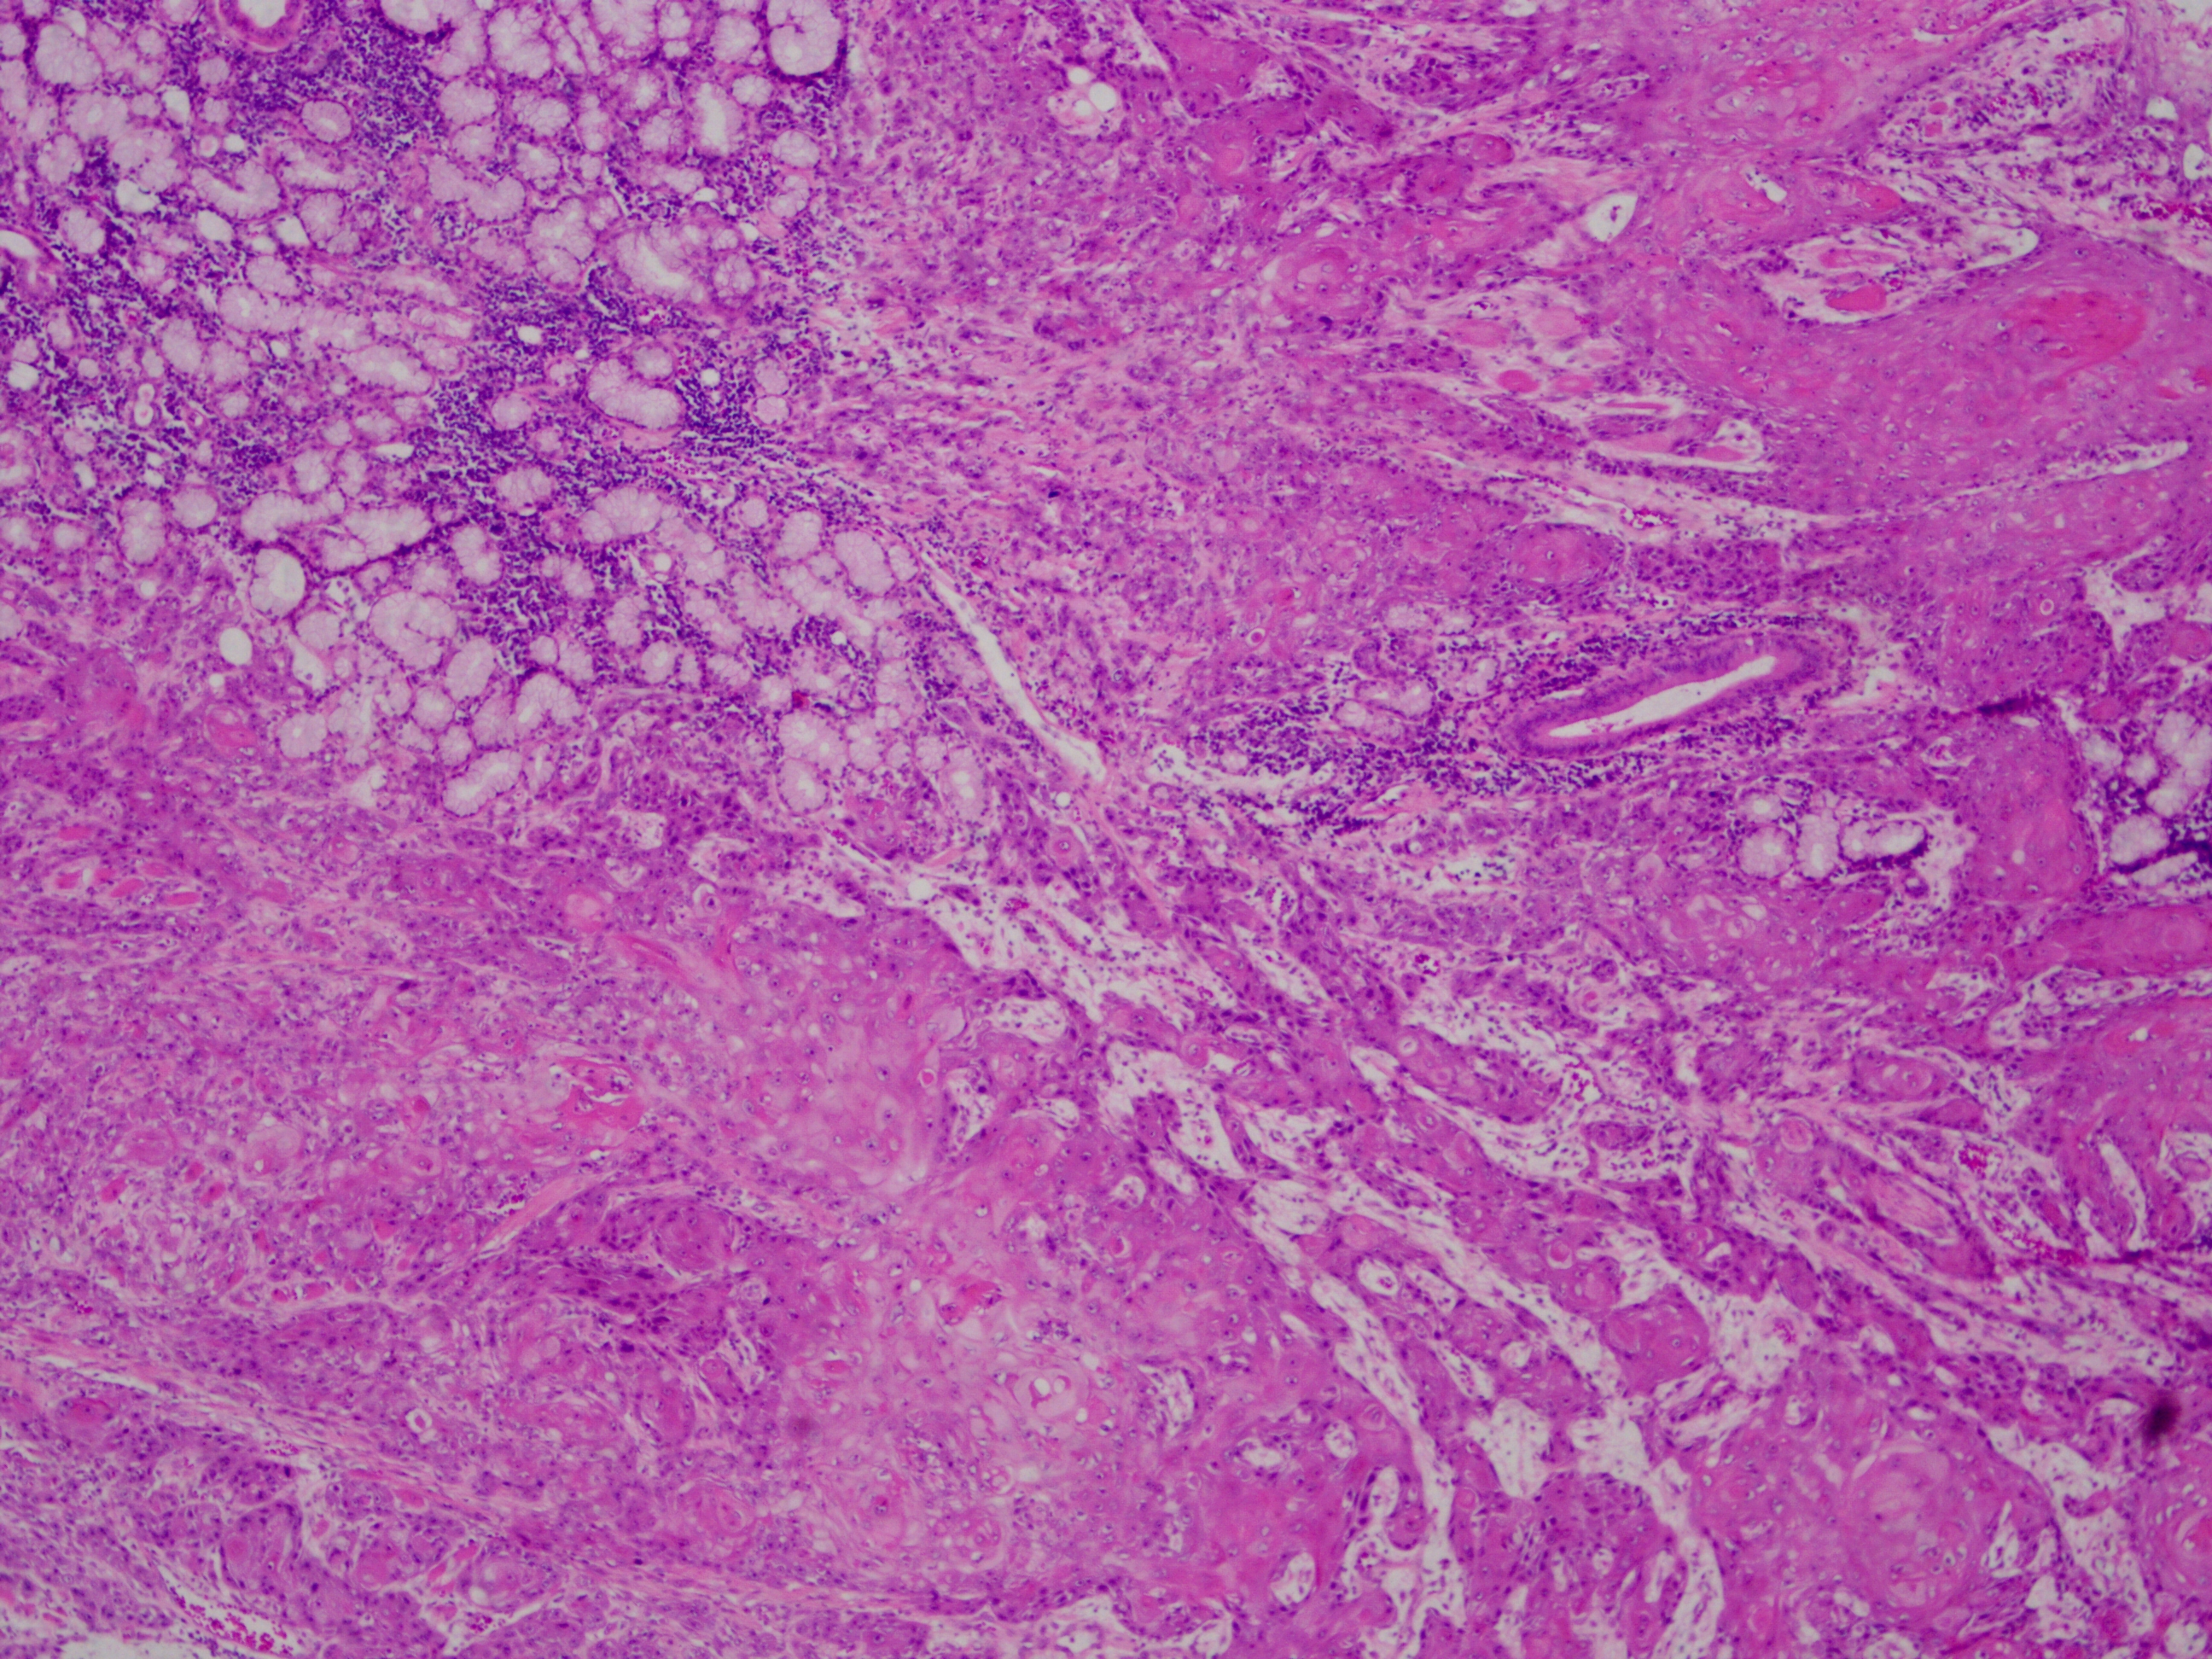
Above: total magnification 40×.
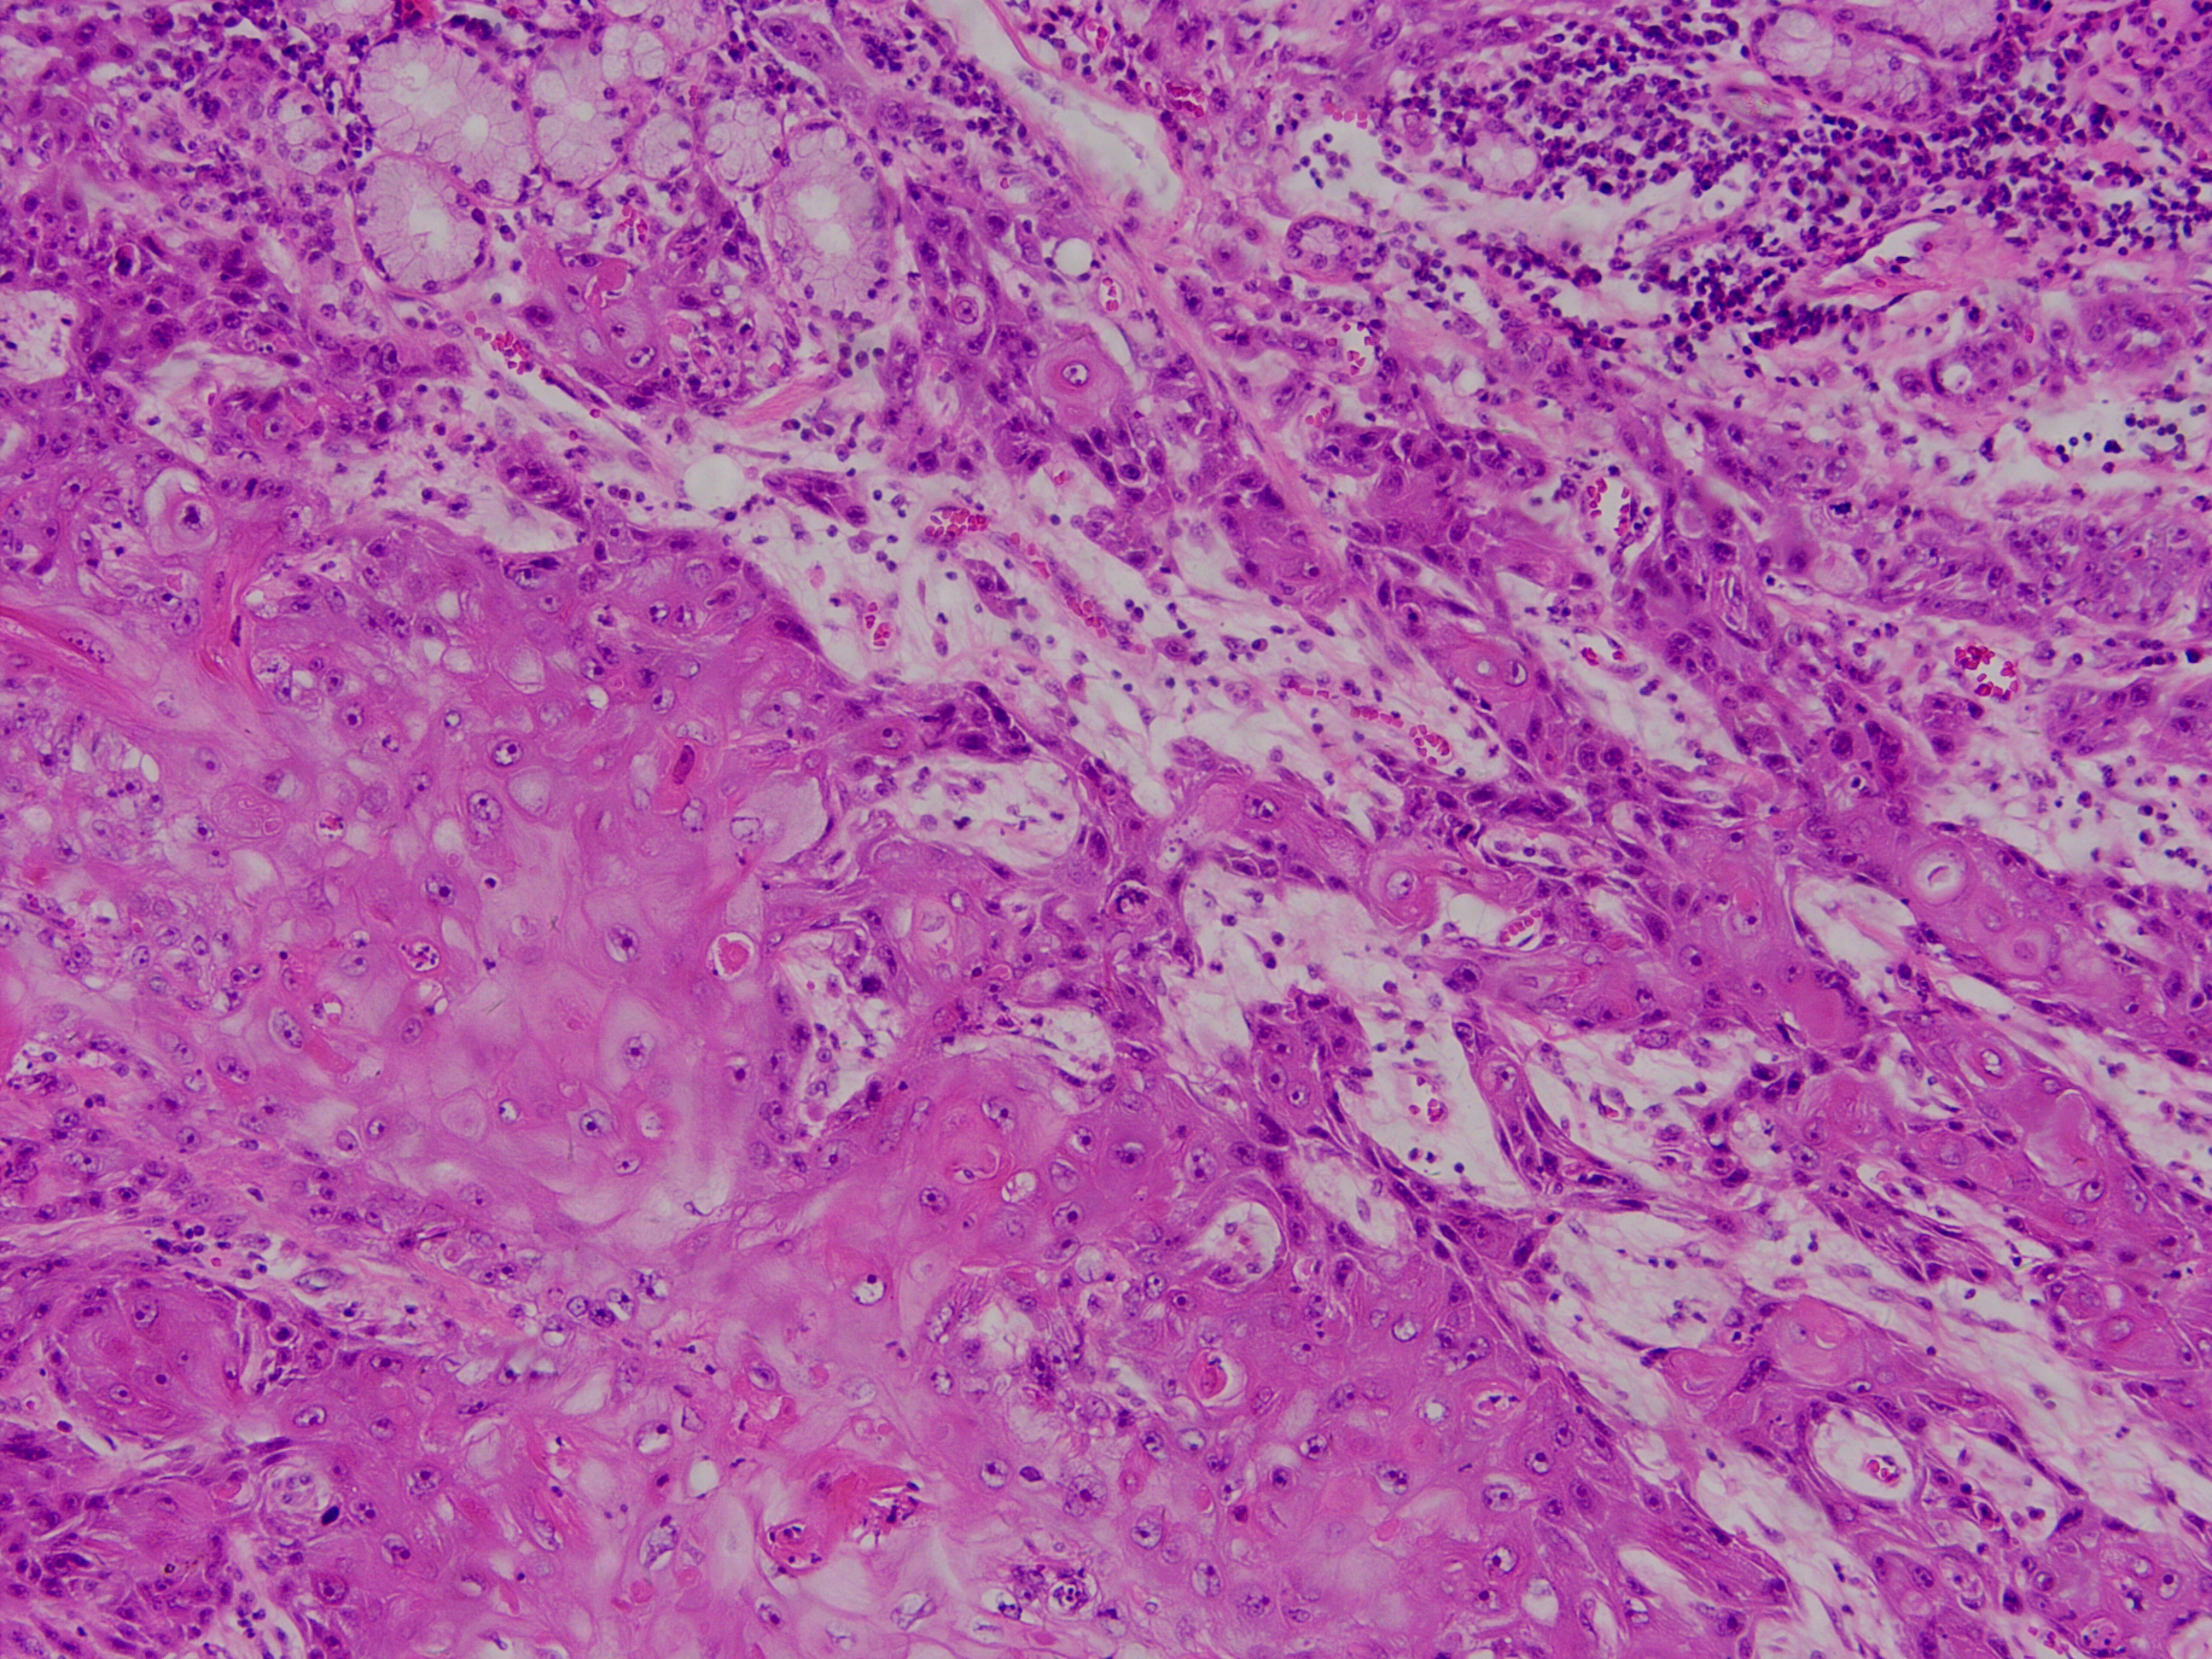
Above: total magnification 100×.
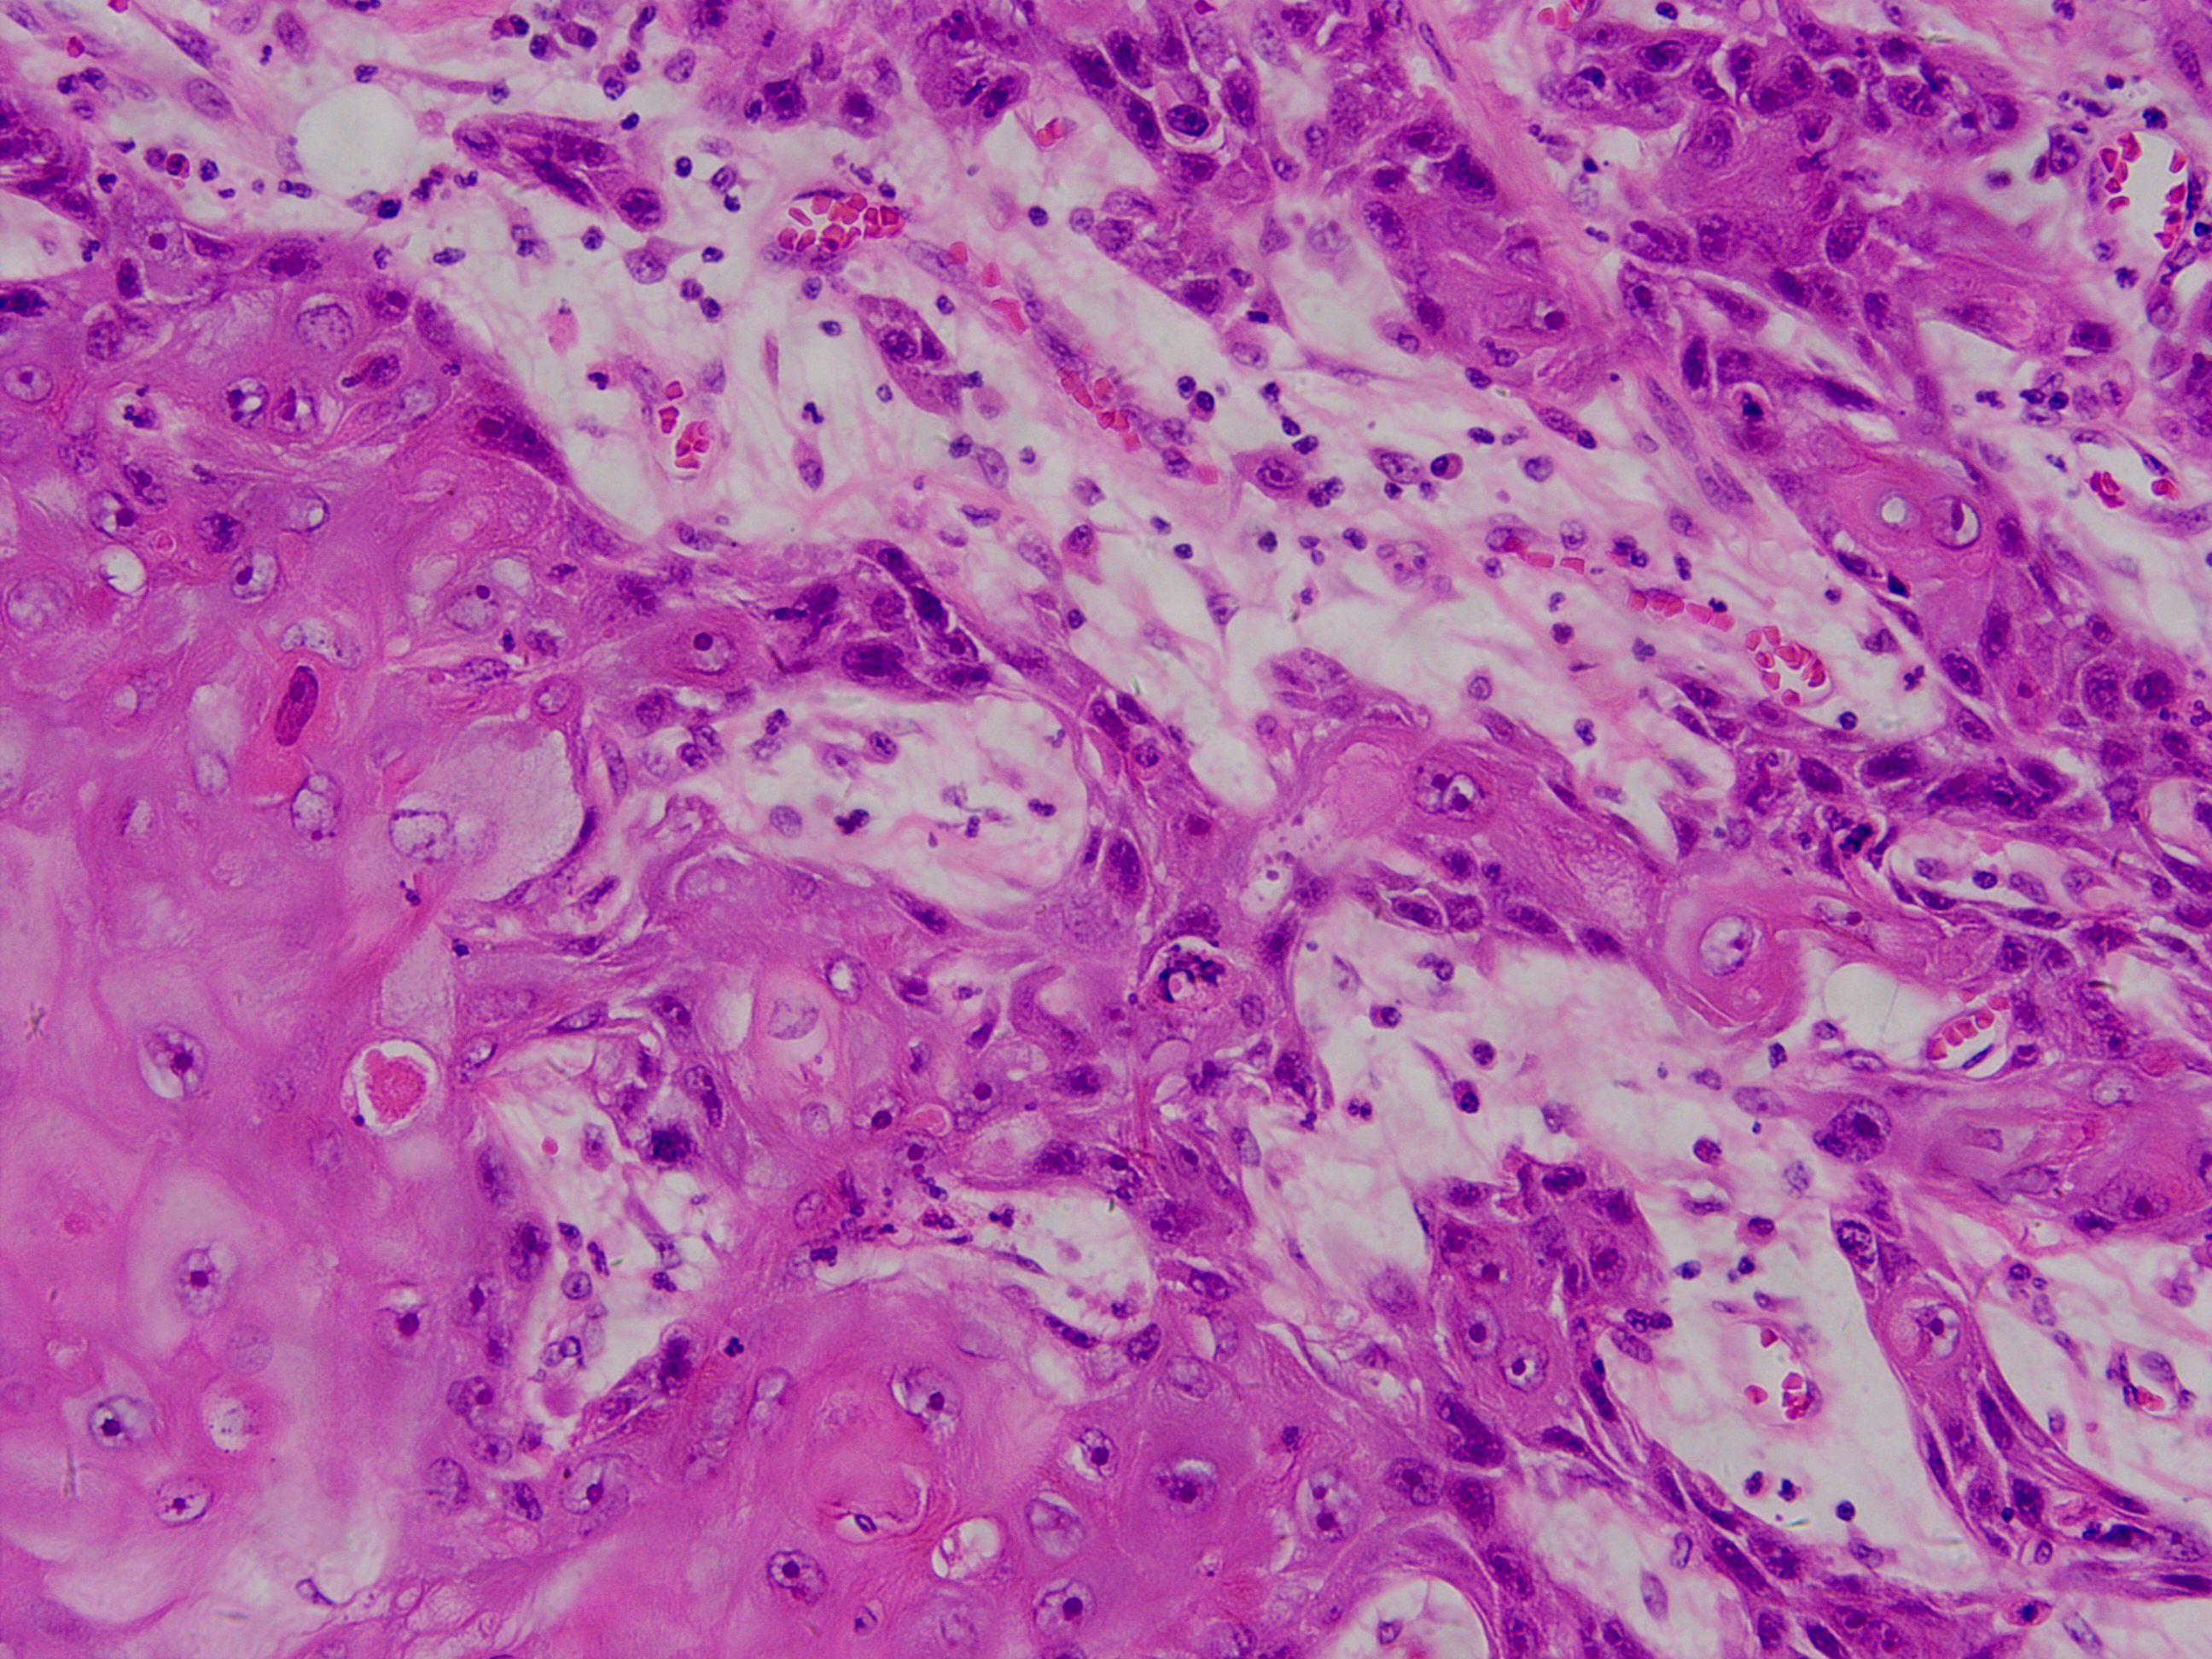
Above: total magnification 200×.
Light microscopy, hematoxylin and eosin stain, tissue from the oropharynx or palate. In view is the center of the lesion.
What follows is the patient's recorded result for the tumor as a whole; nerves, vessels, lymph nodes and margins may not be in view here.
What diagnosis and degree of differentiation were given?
Squamous cell carcinoma (SCC), well differentiated.
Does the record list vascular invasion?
No.
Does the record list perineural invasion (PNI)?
Yes.
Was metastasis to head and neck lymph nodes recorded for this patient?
Yes, this was recorded.
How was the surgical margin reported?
Clear of tumor.